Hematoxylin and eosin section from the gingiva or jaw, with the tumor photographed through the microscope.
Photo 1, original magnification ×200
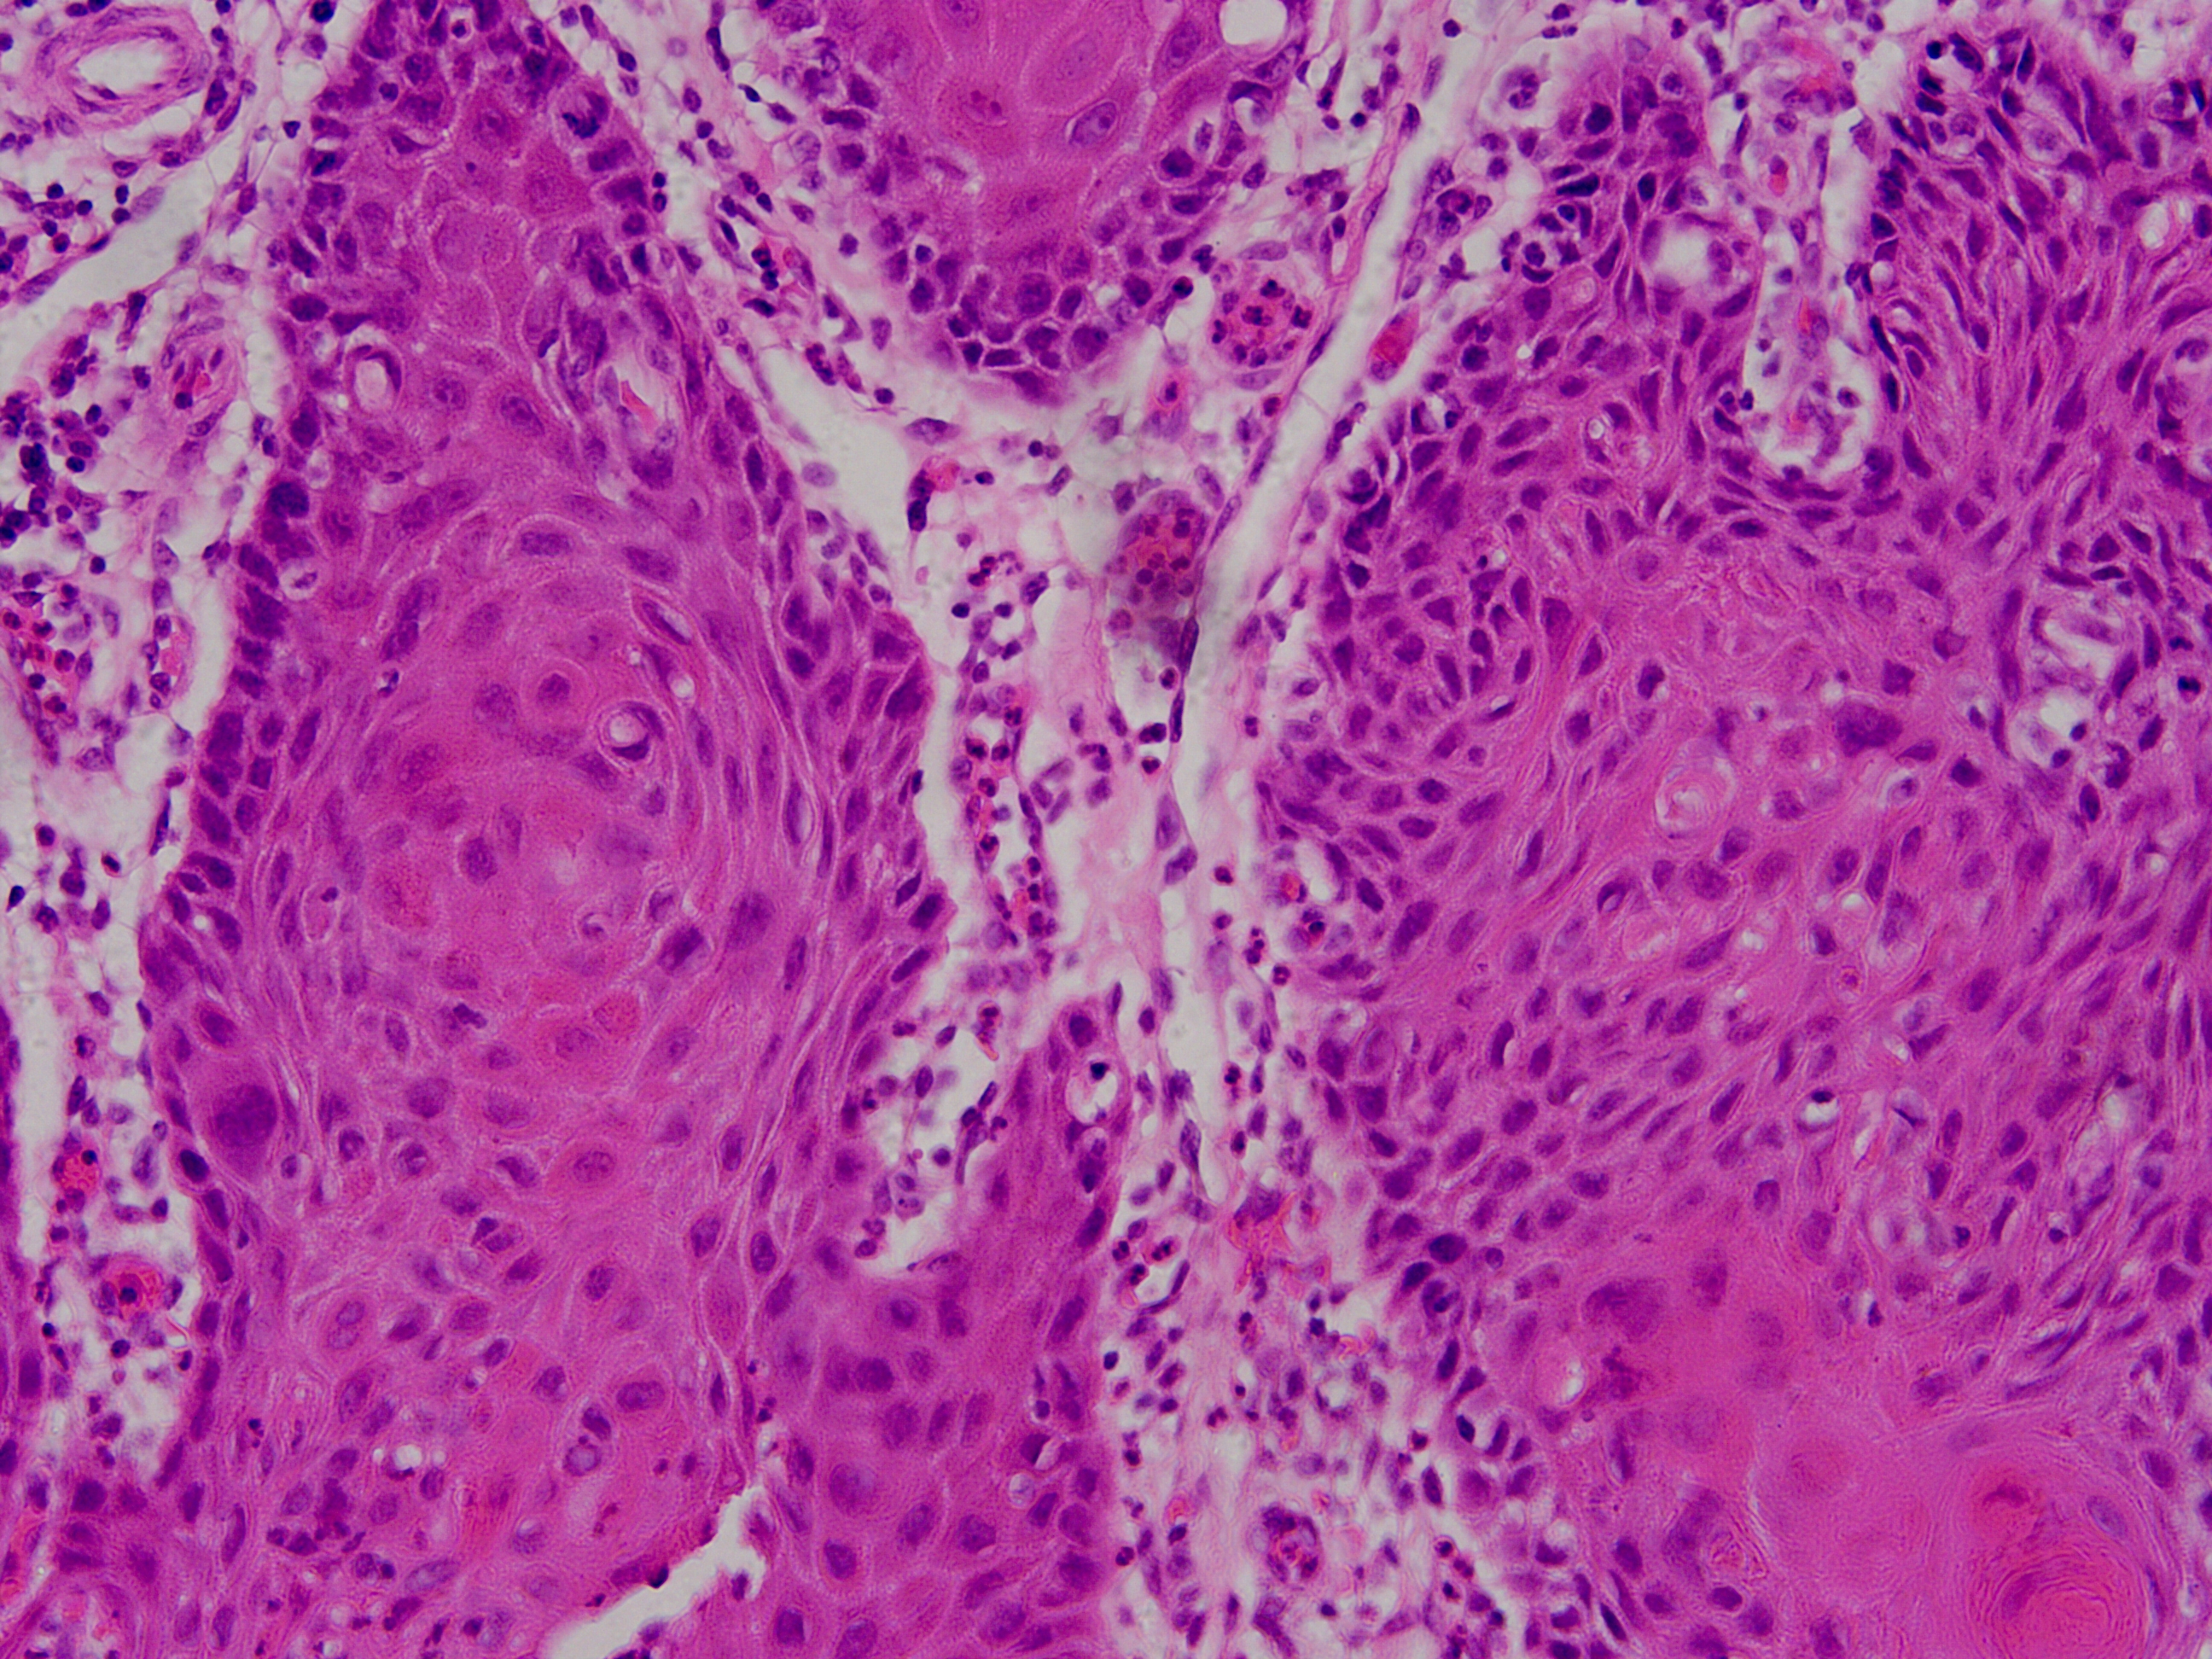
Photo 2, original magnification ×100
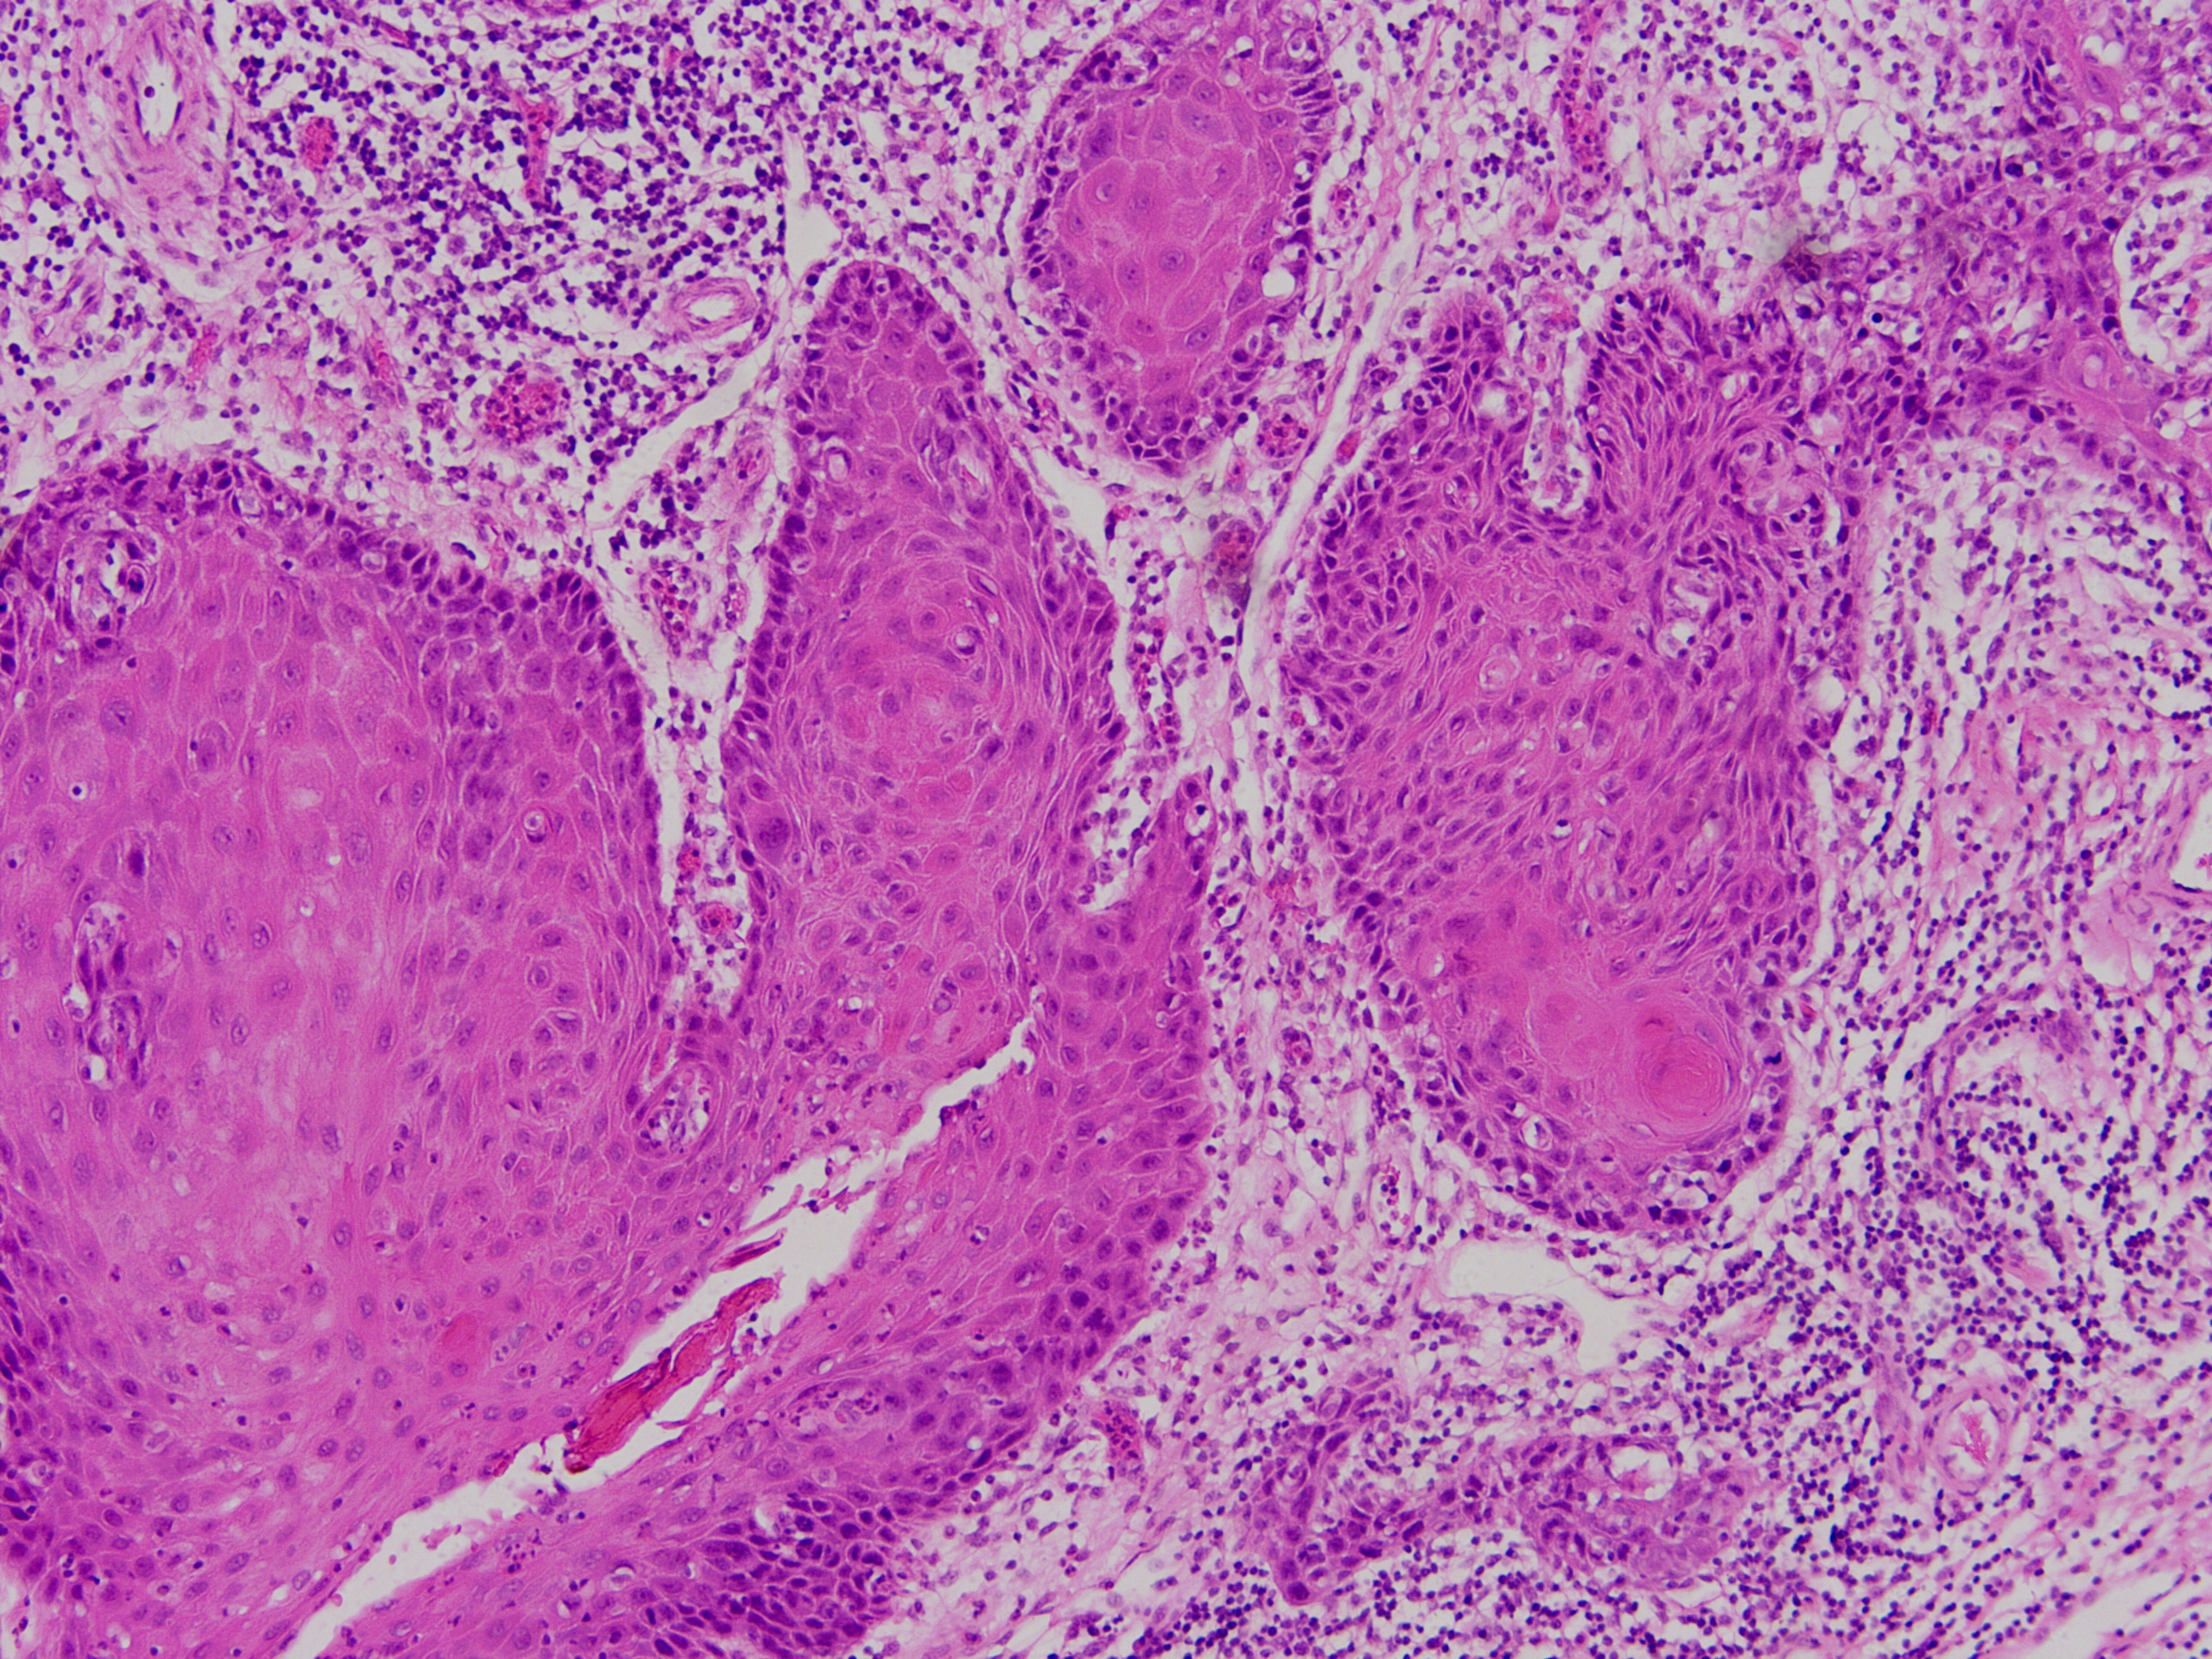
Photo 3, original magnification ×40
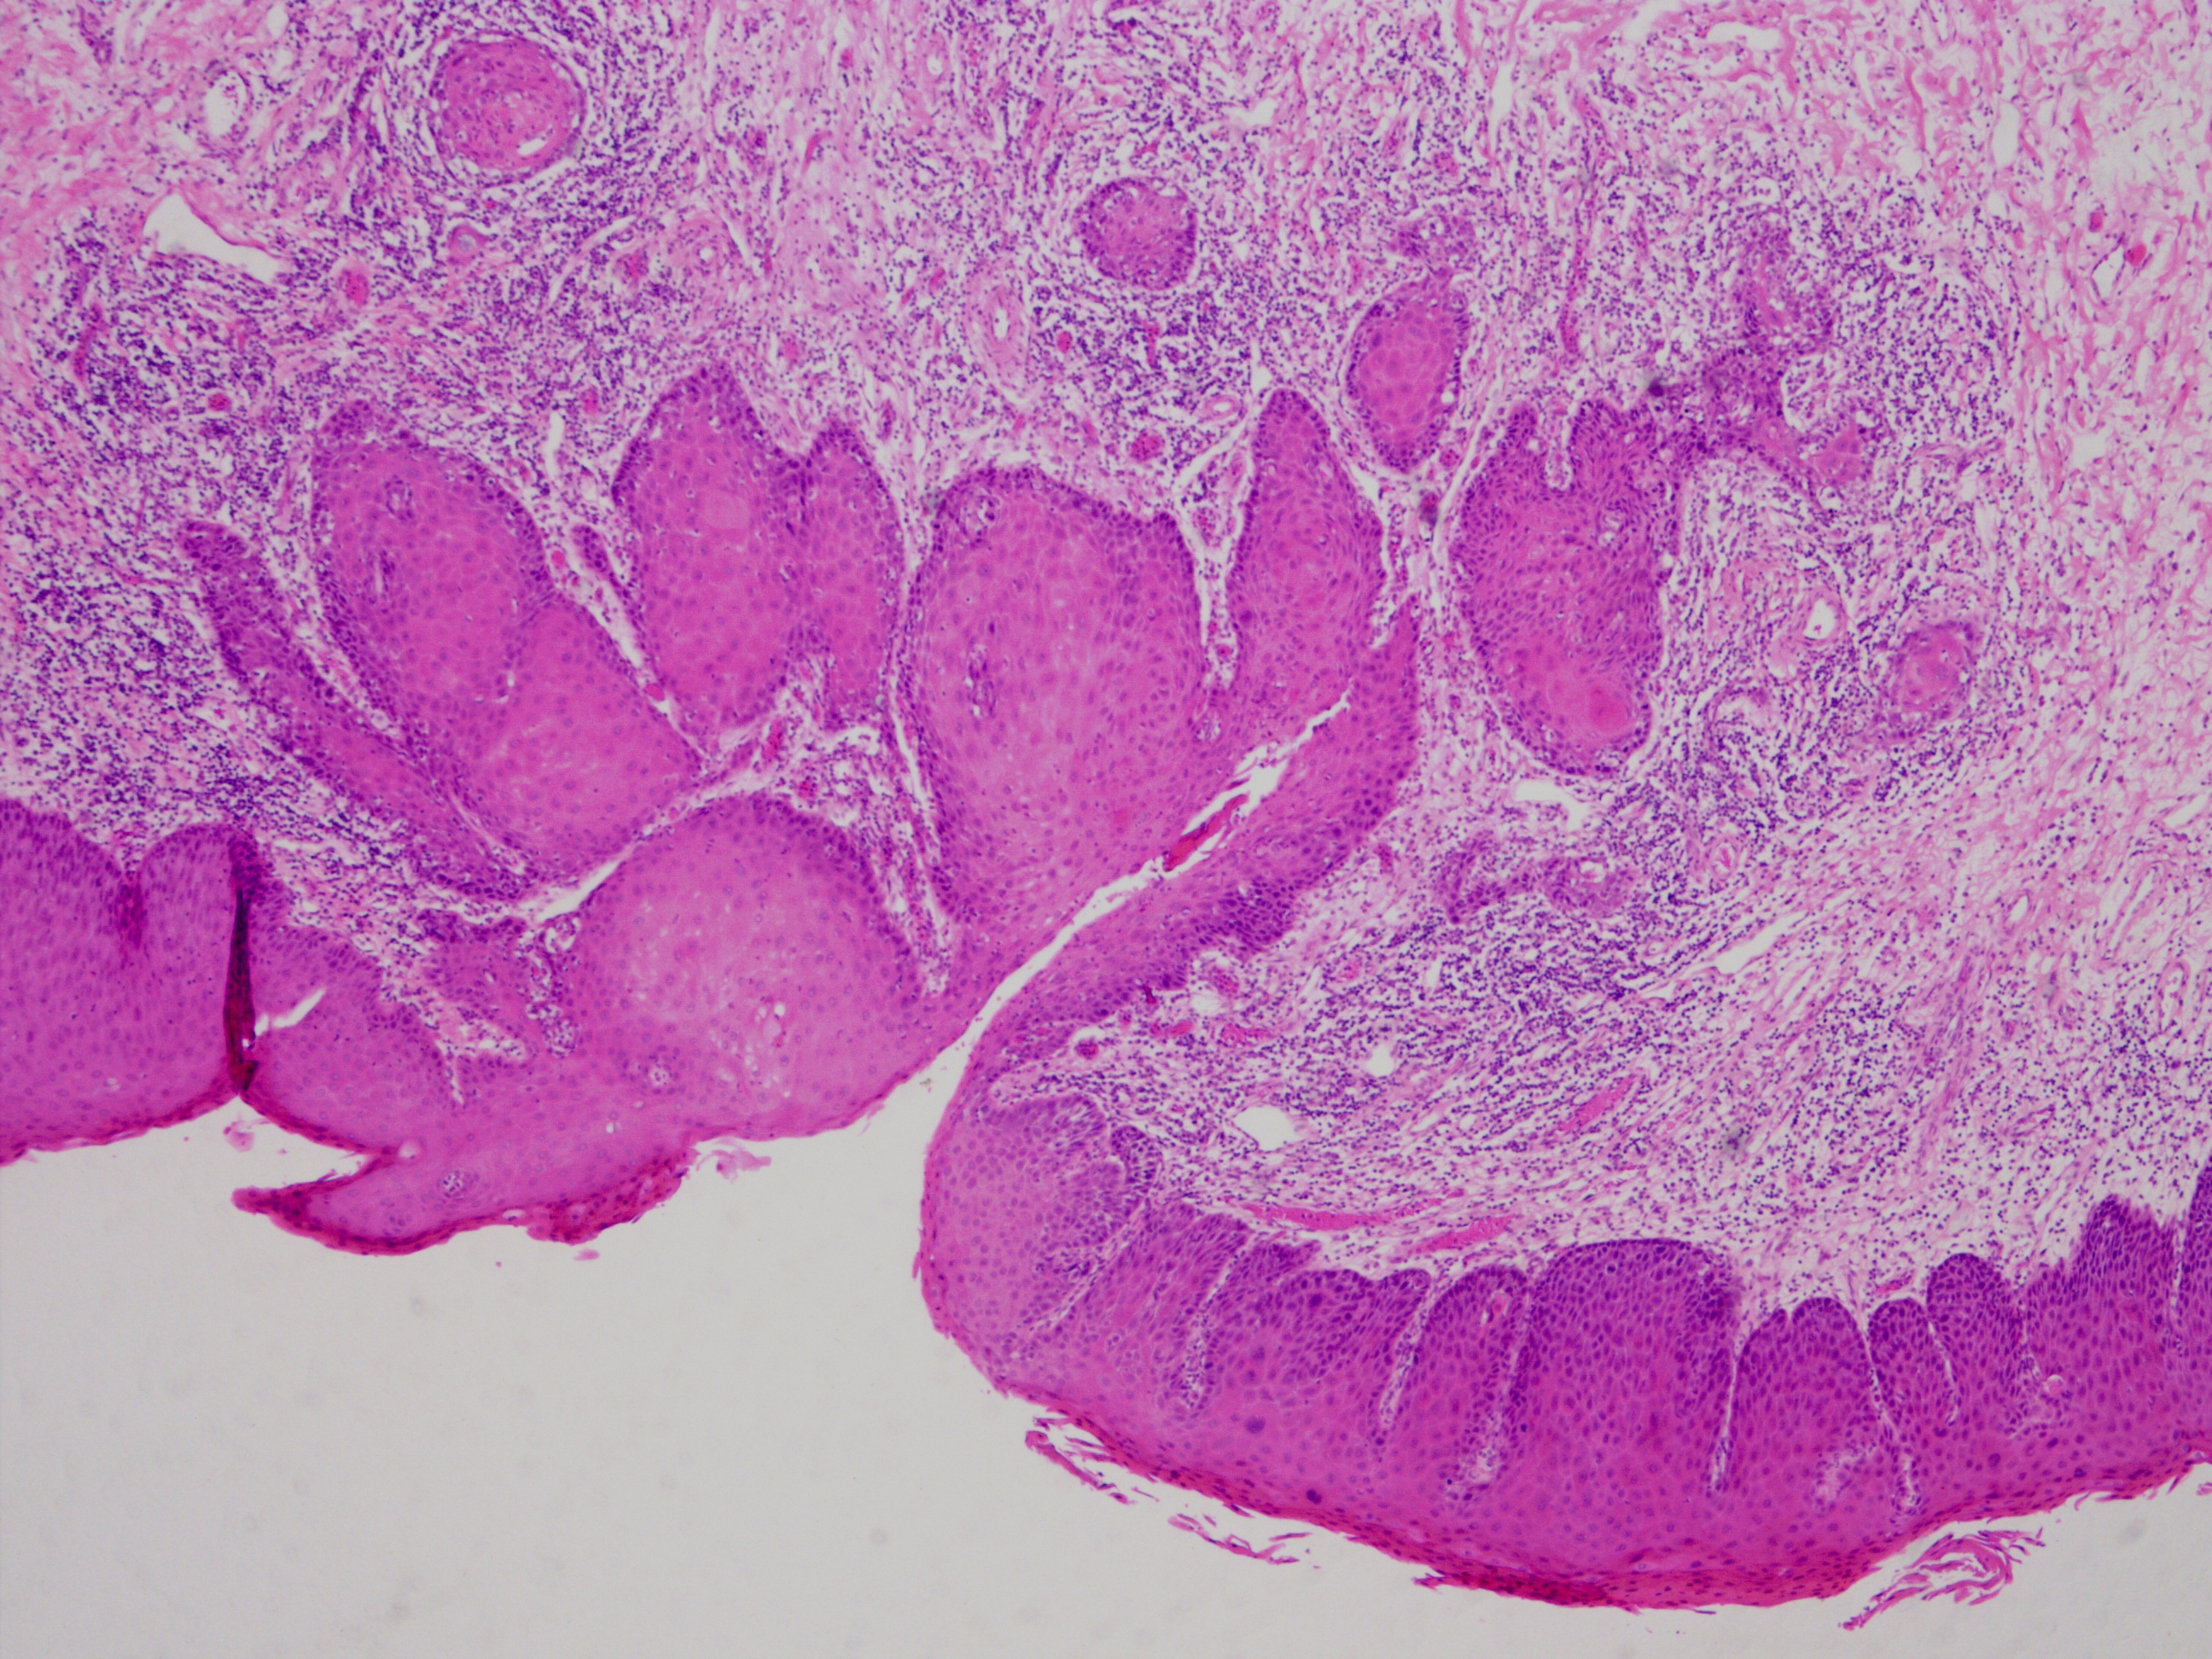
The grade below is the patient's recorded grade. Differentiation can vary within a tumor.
The patient's tumor was reported as squamous cell carcinoma (SCC), moderately differentiated.